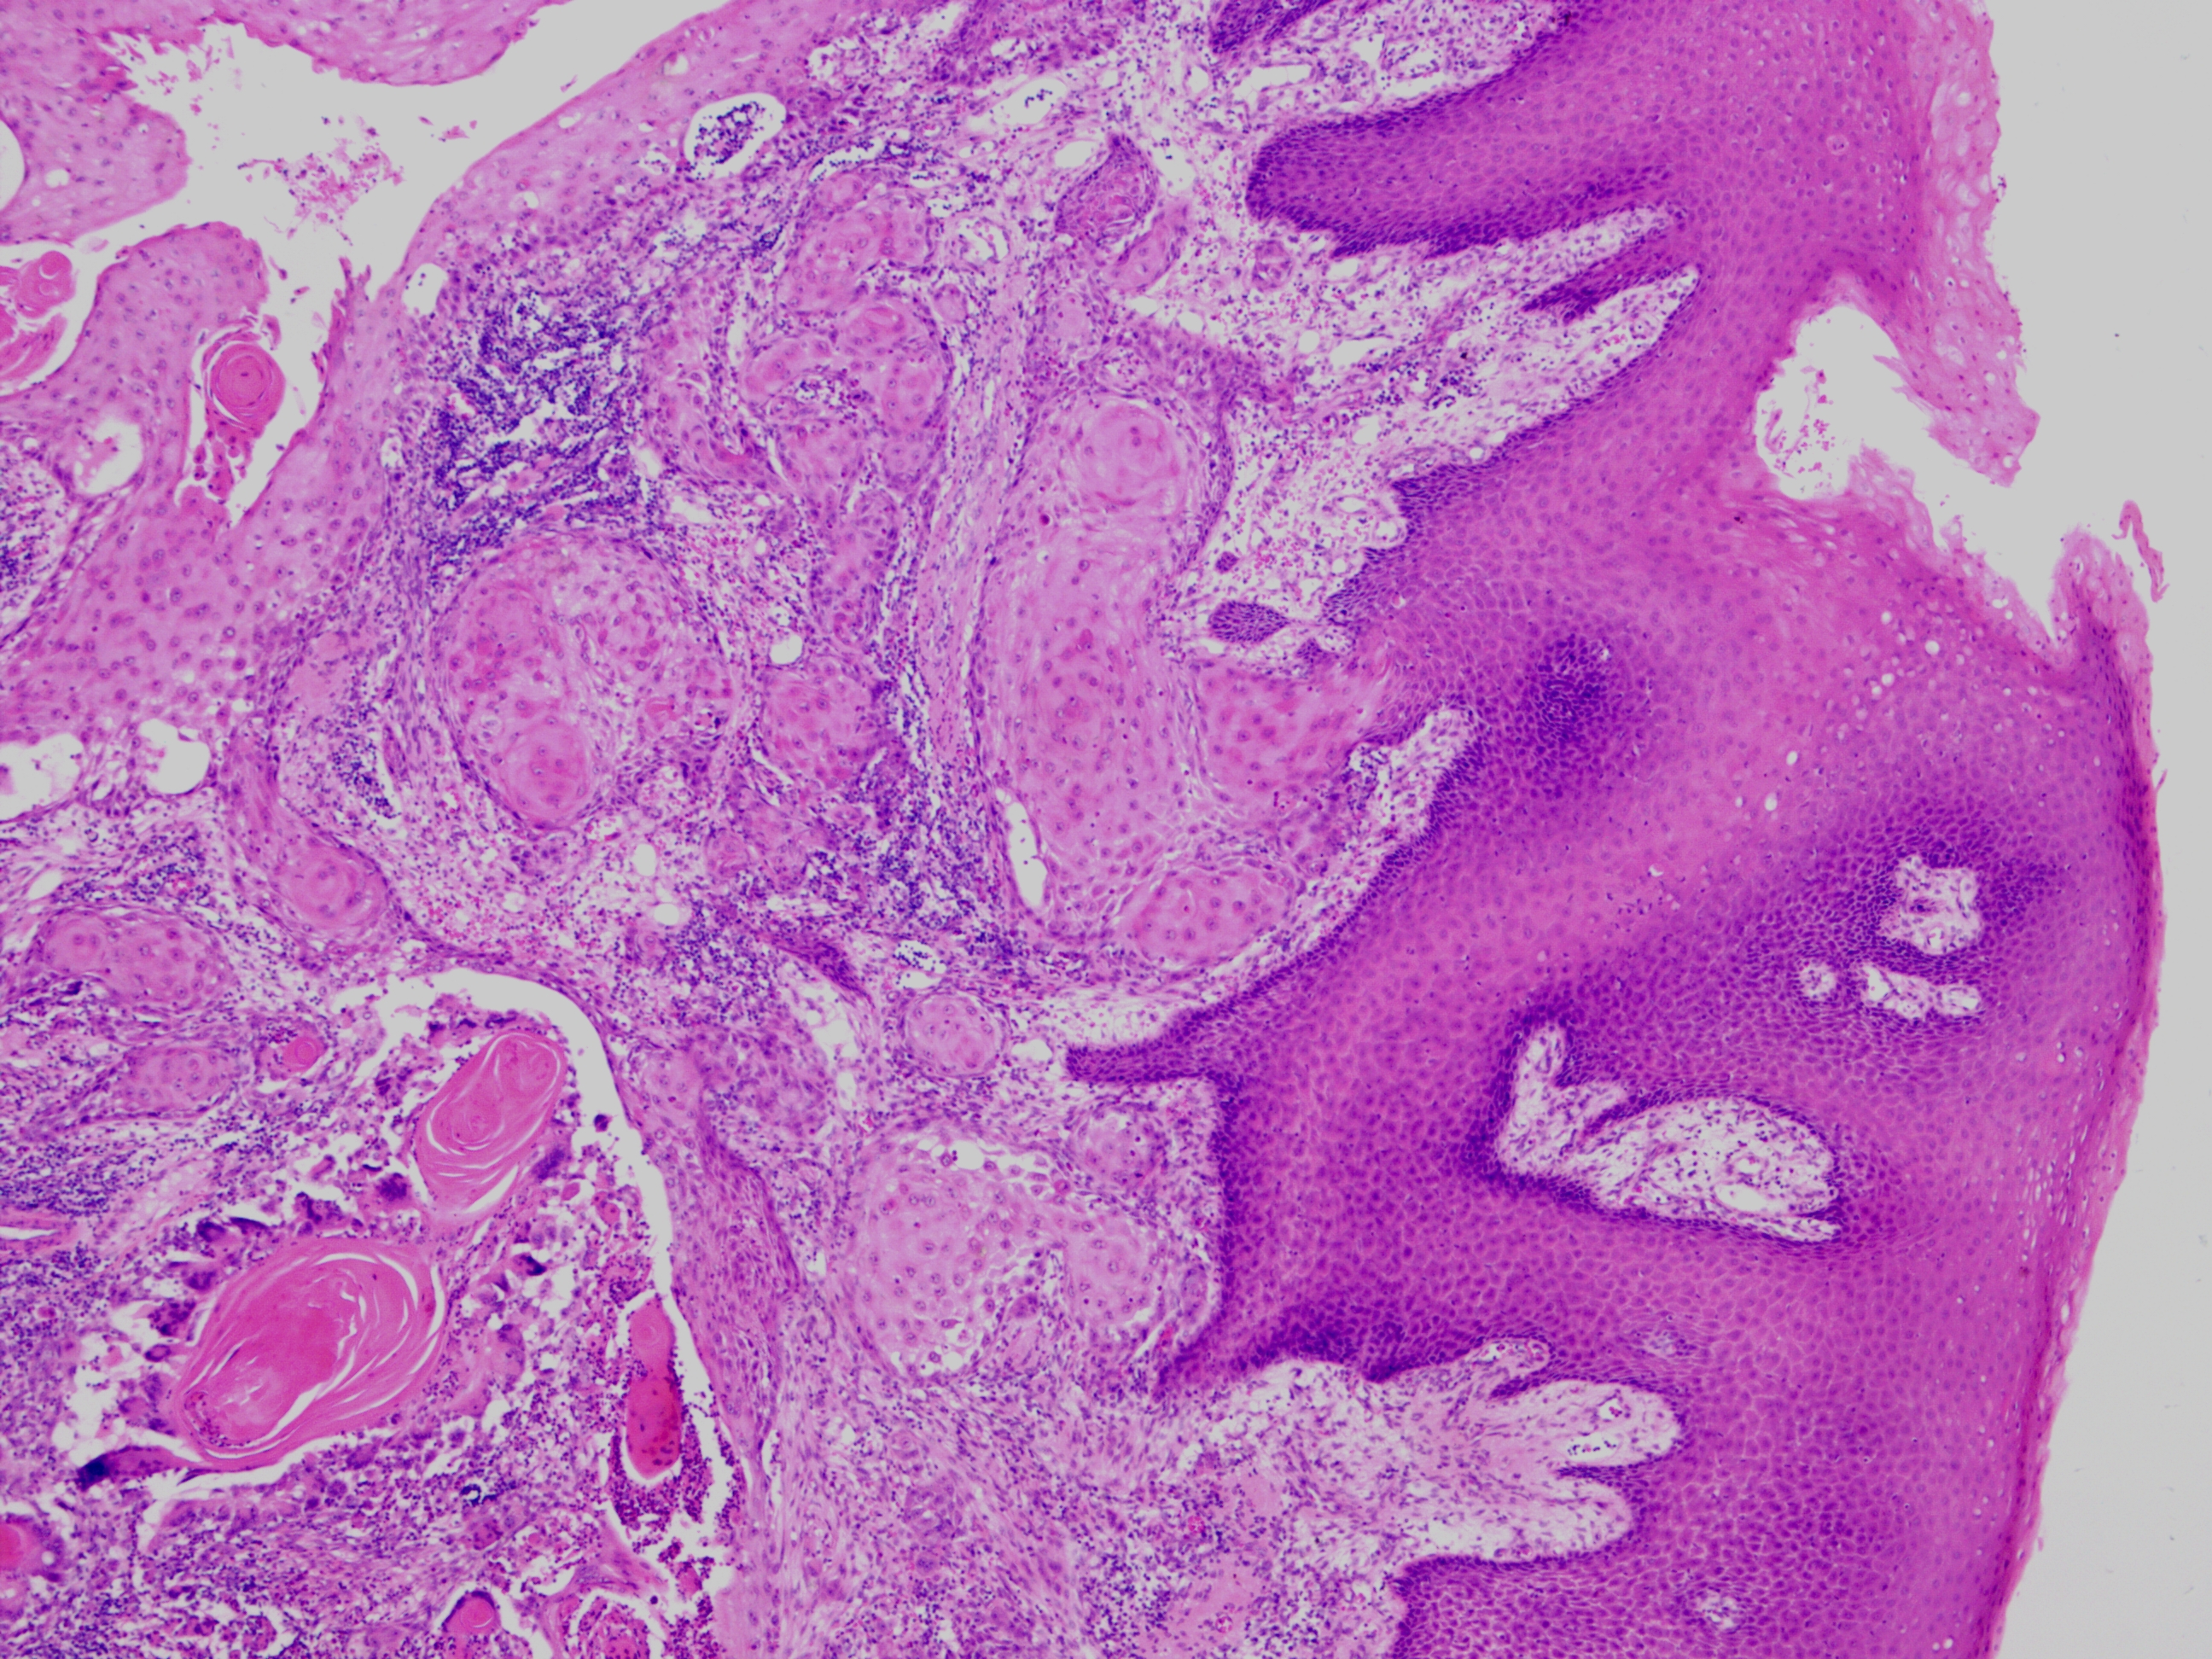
(H&E, 4× objective)
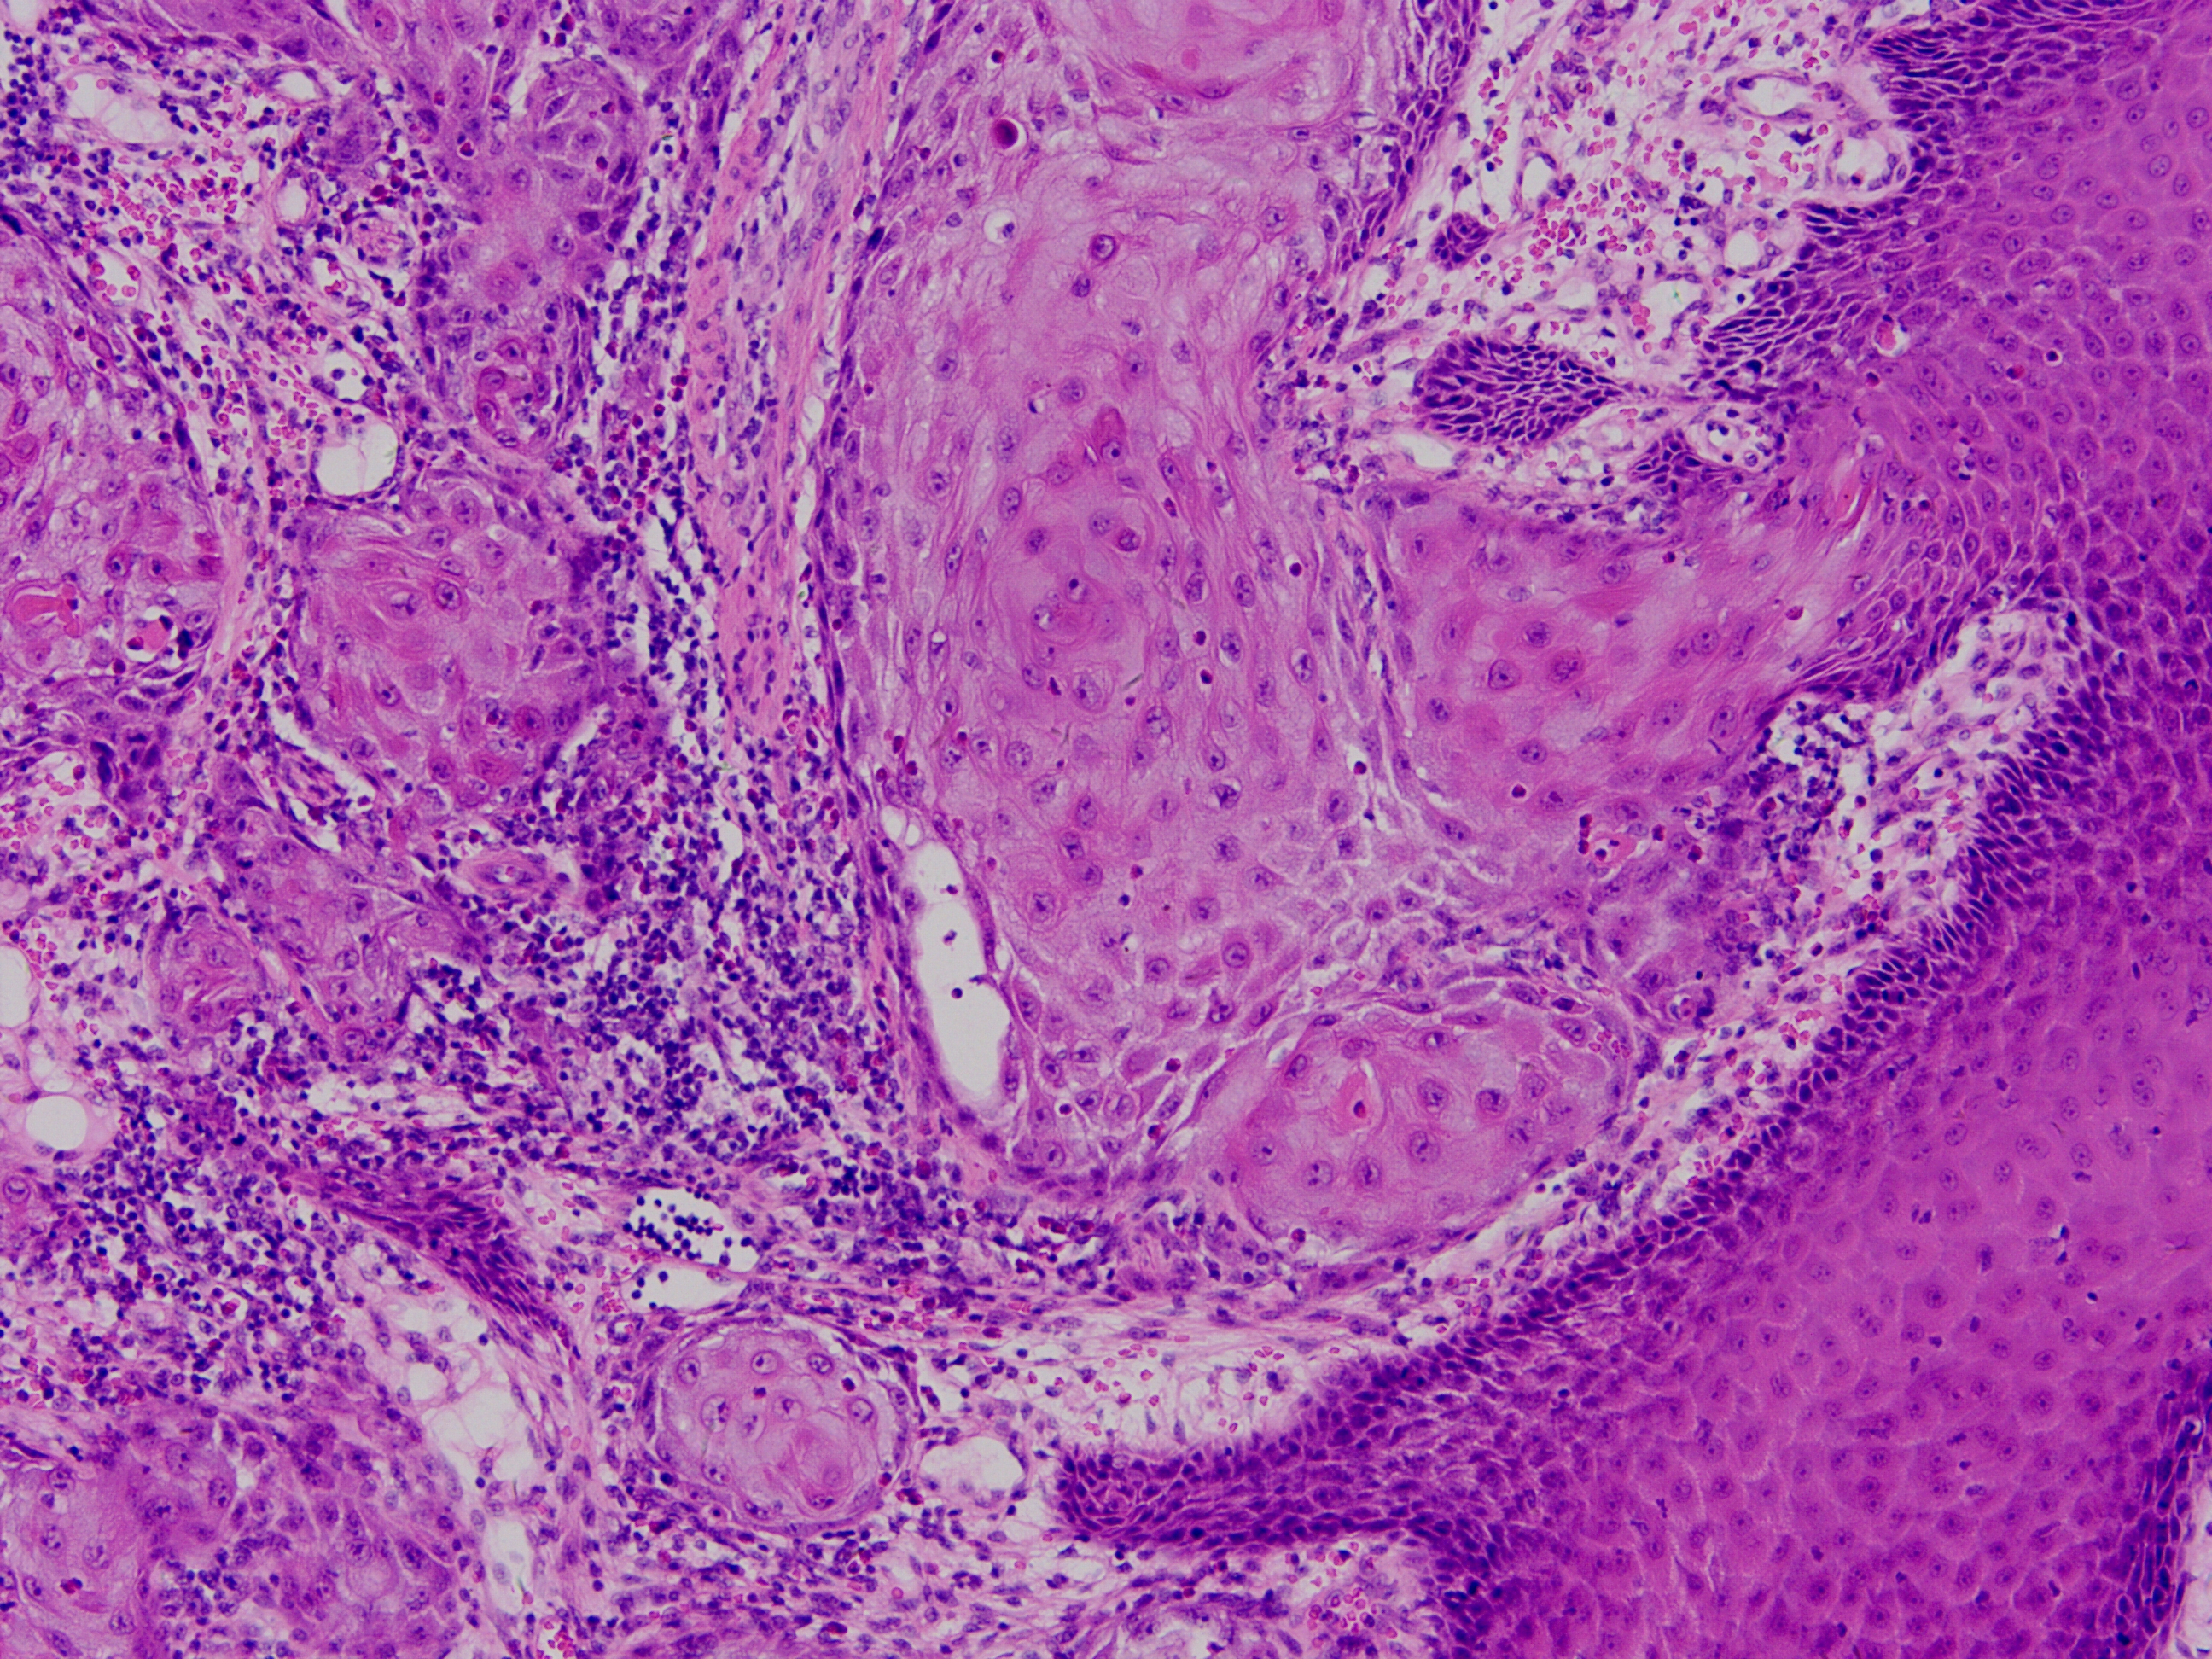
(H&E, 10× objective)
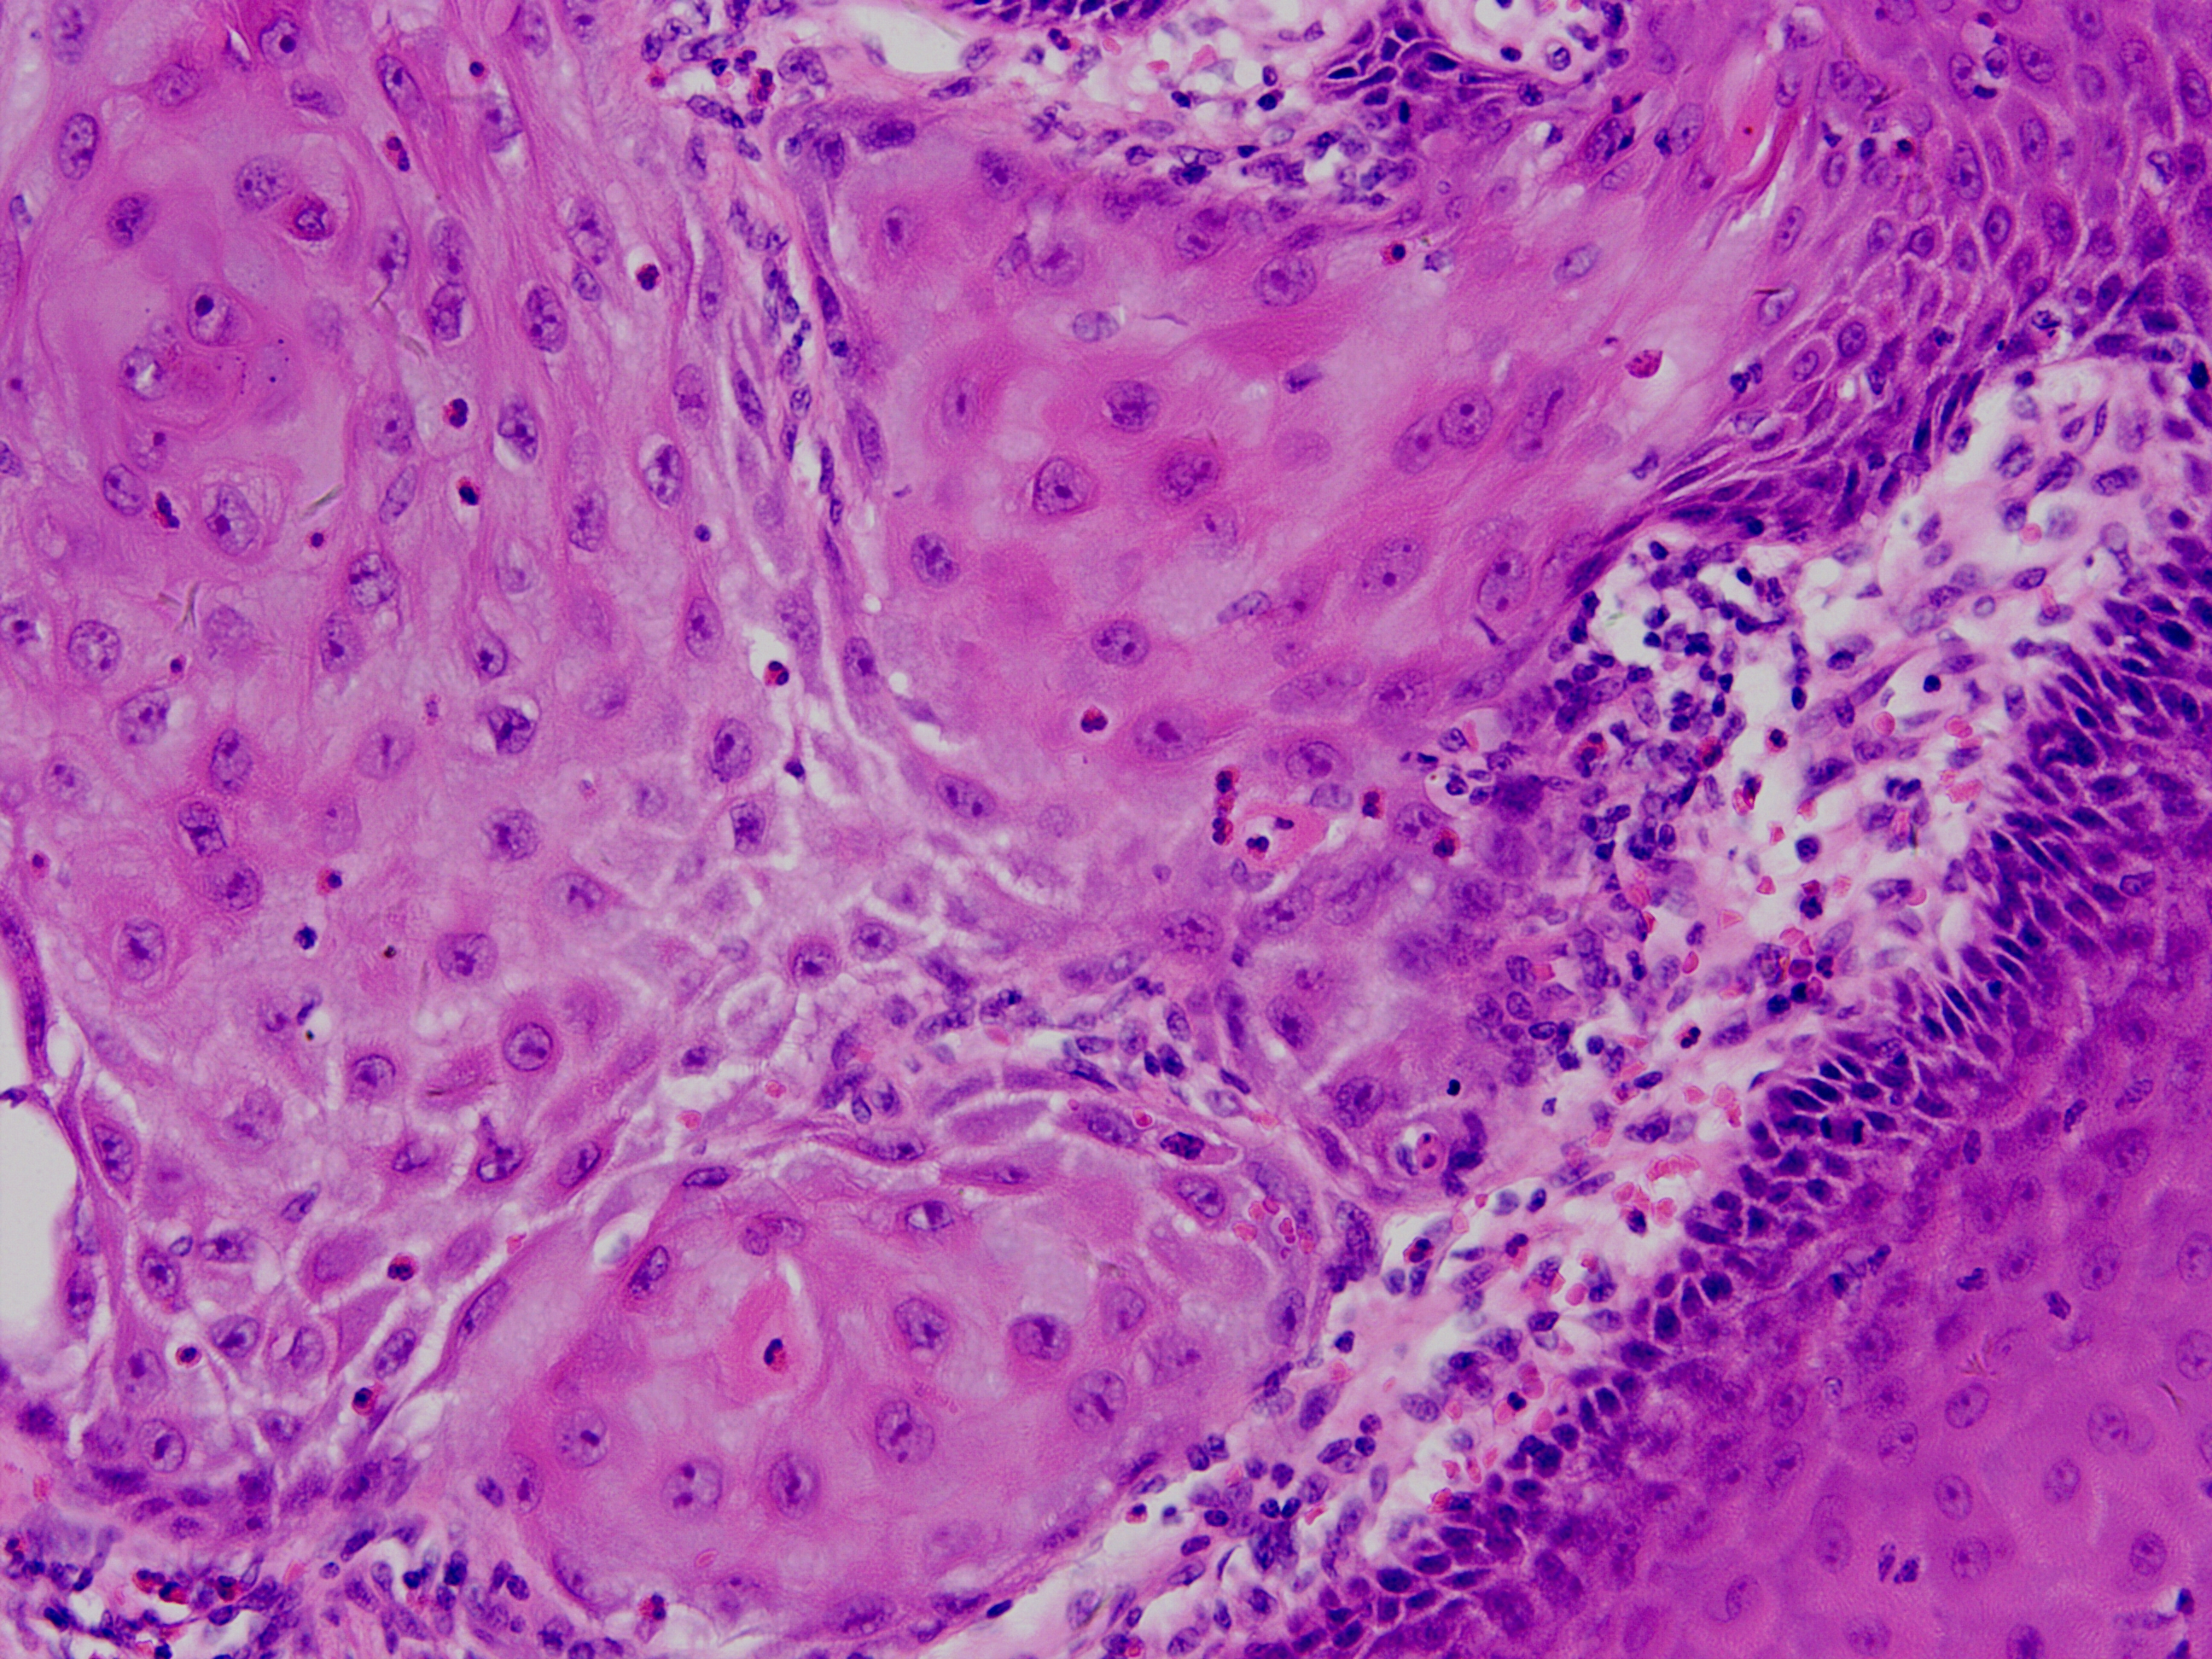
(H&E, 20× objective)
Three microscope photos: a lesion removed from the tongue, stained with H&E, showing the tumor.
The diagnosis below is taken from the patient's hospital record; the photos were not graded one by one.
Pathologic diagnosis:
Squamous cell carcinoma (SCC), moderately differentiated.